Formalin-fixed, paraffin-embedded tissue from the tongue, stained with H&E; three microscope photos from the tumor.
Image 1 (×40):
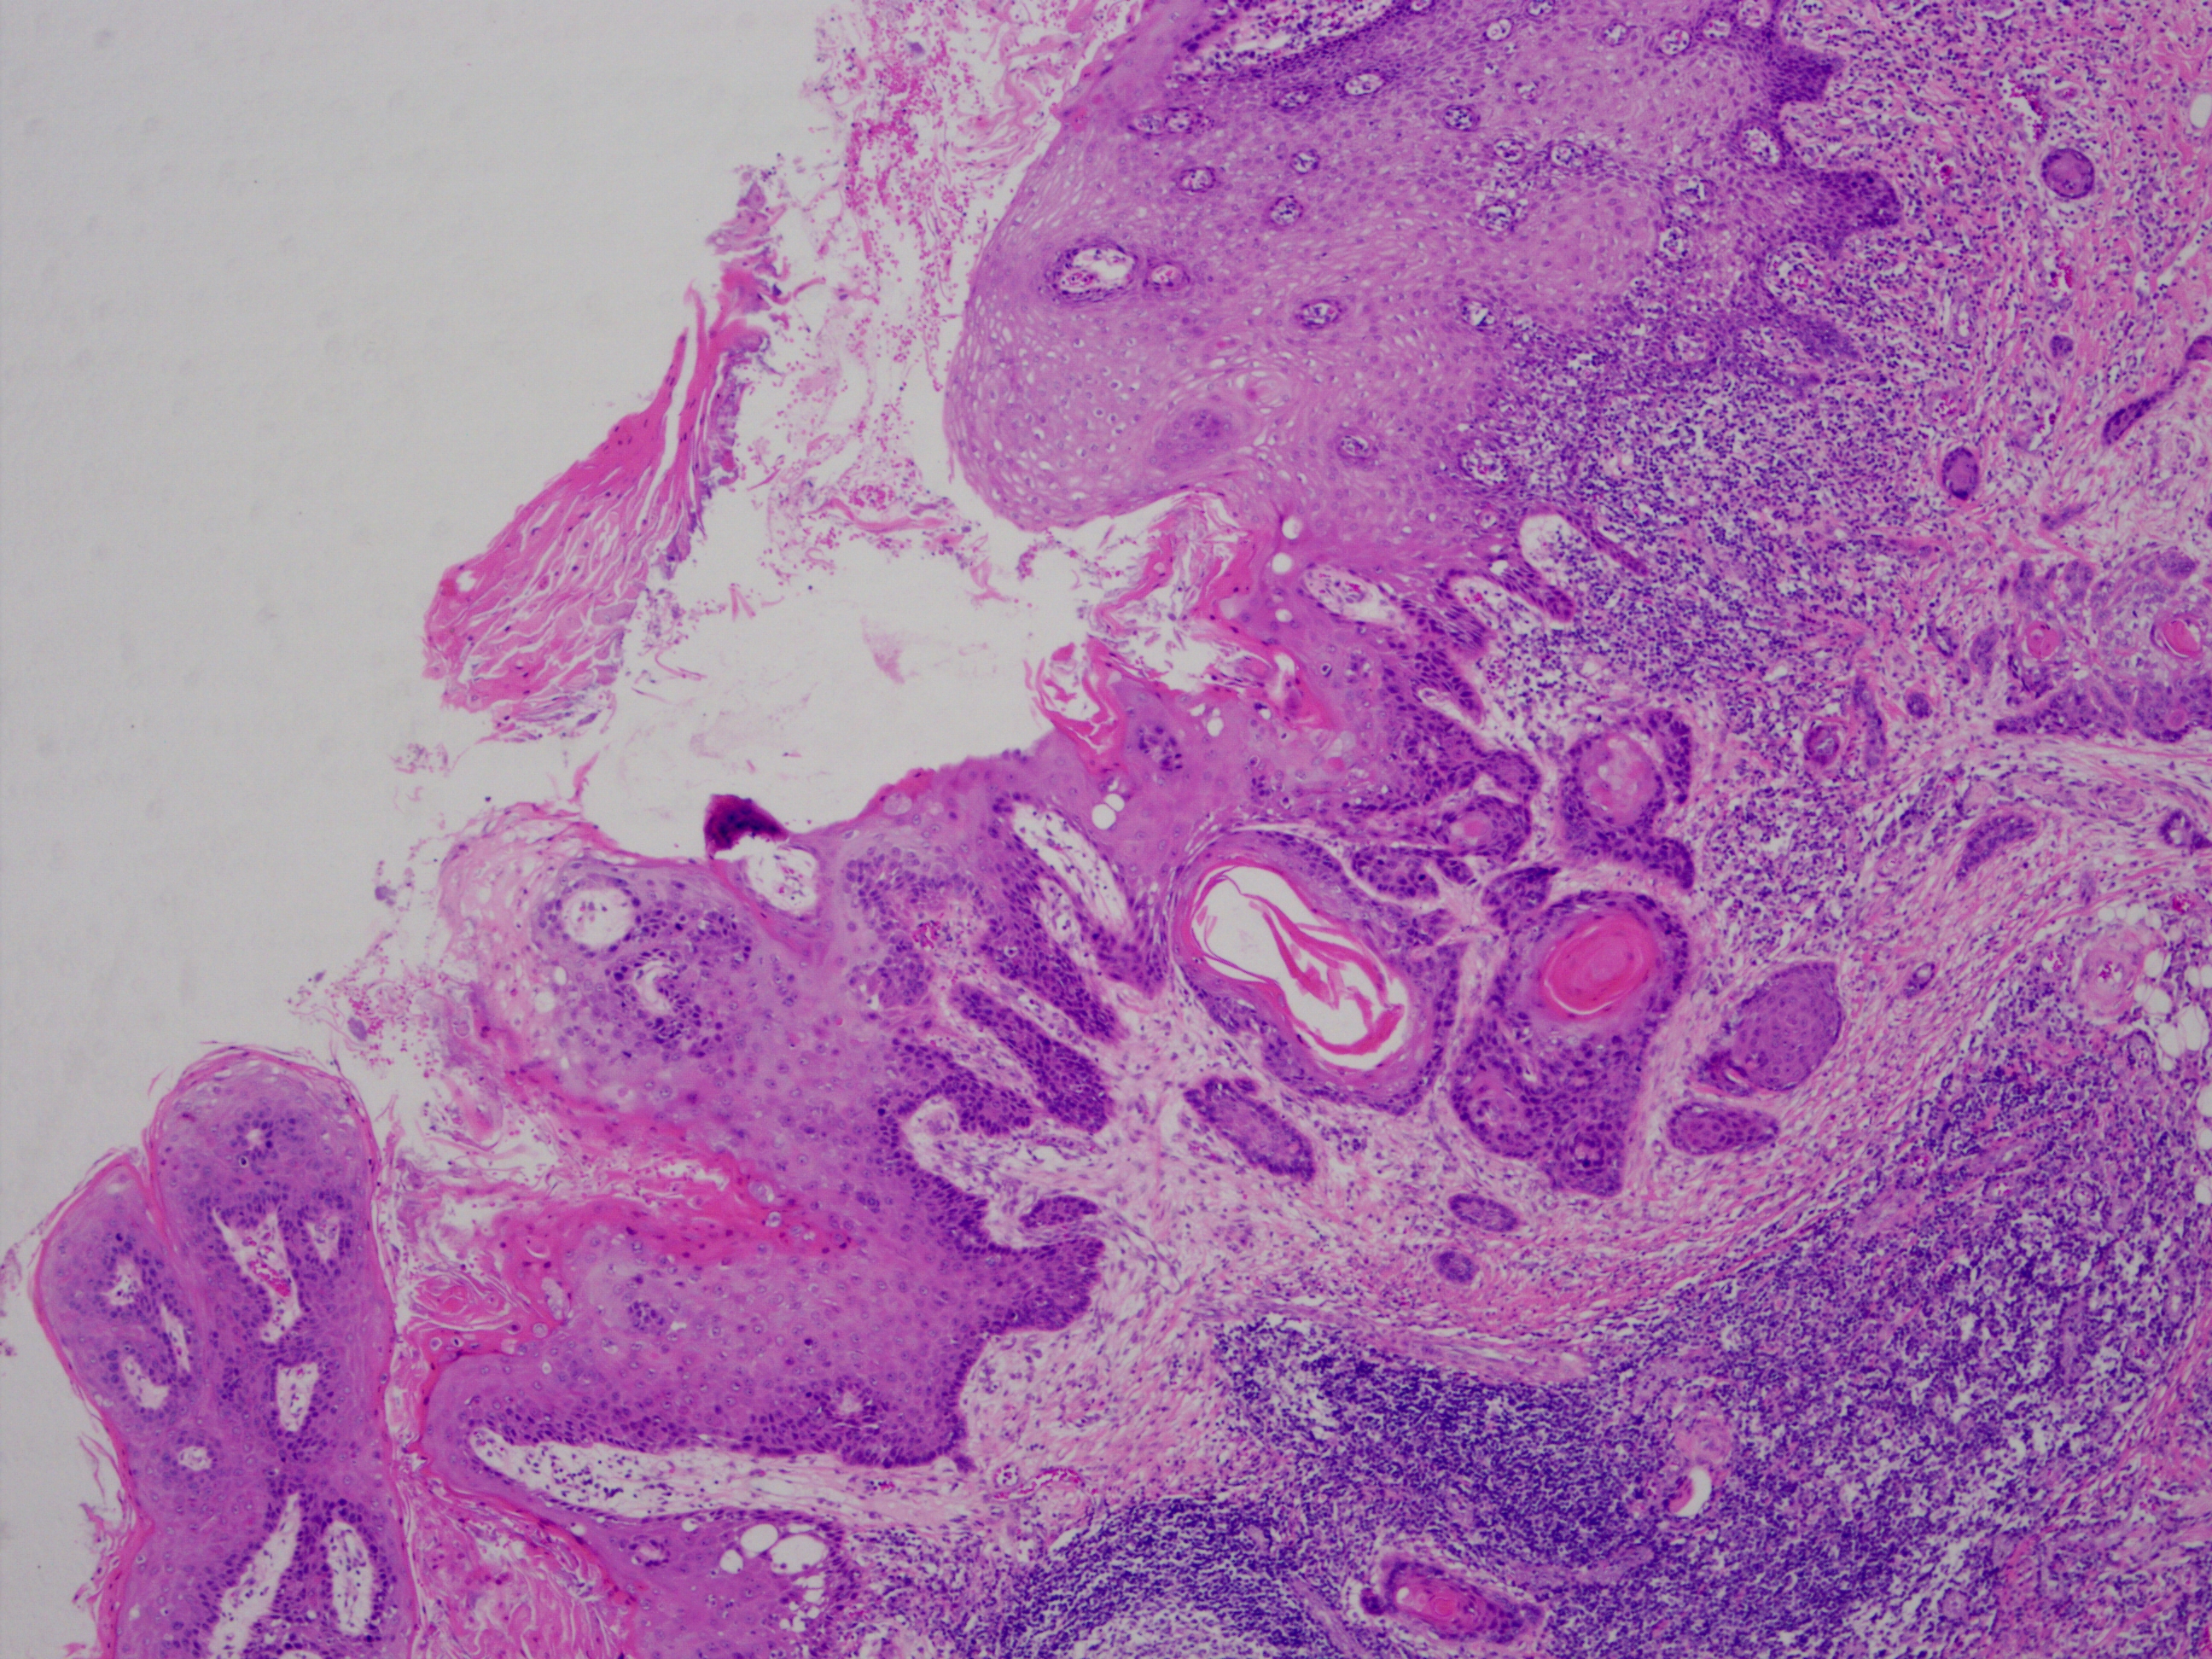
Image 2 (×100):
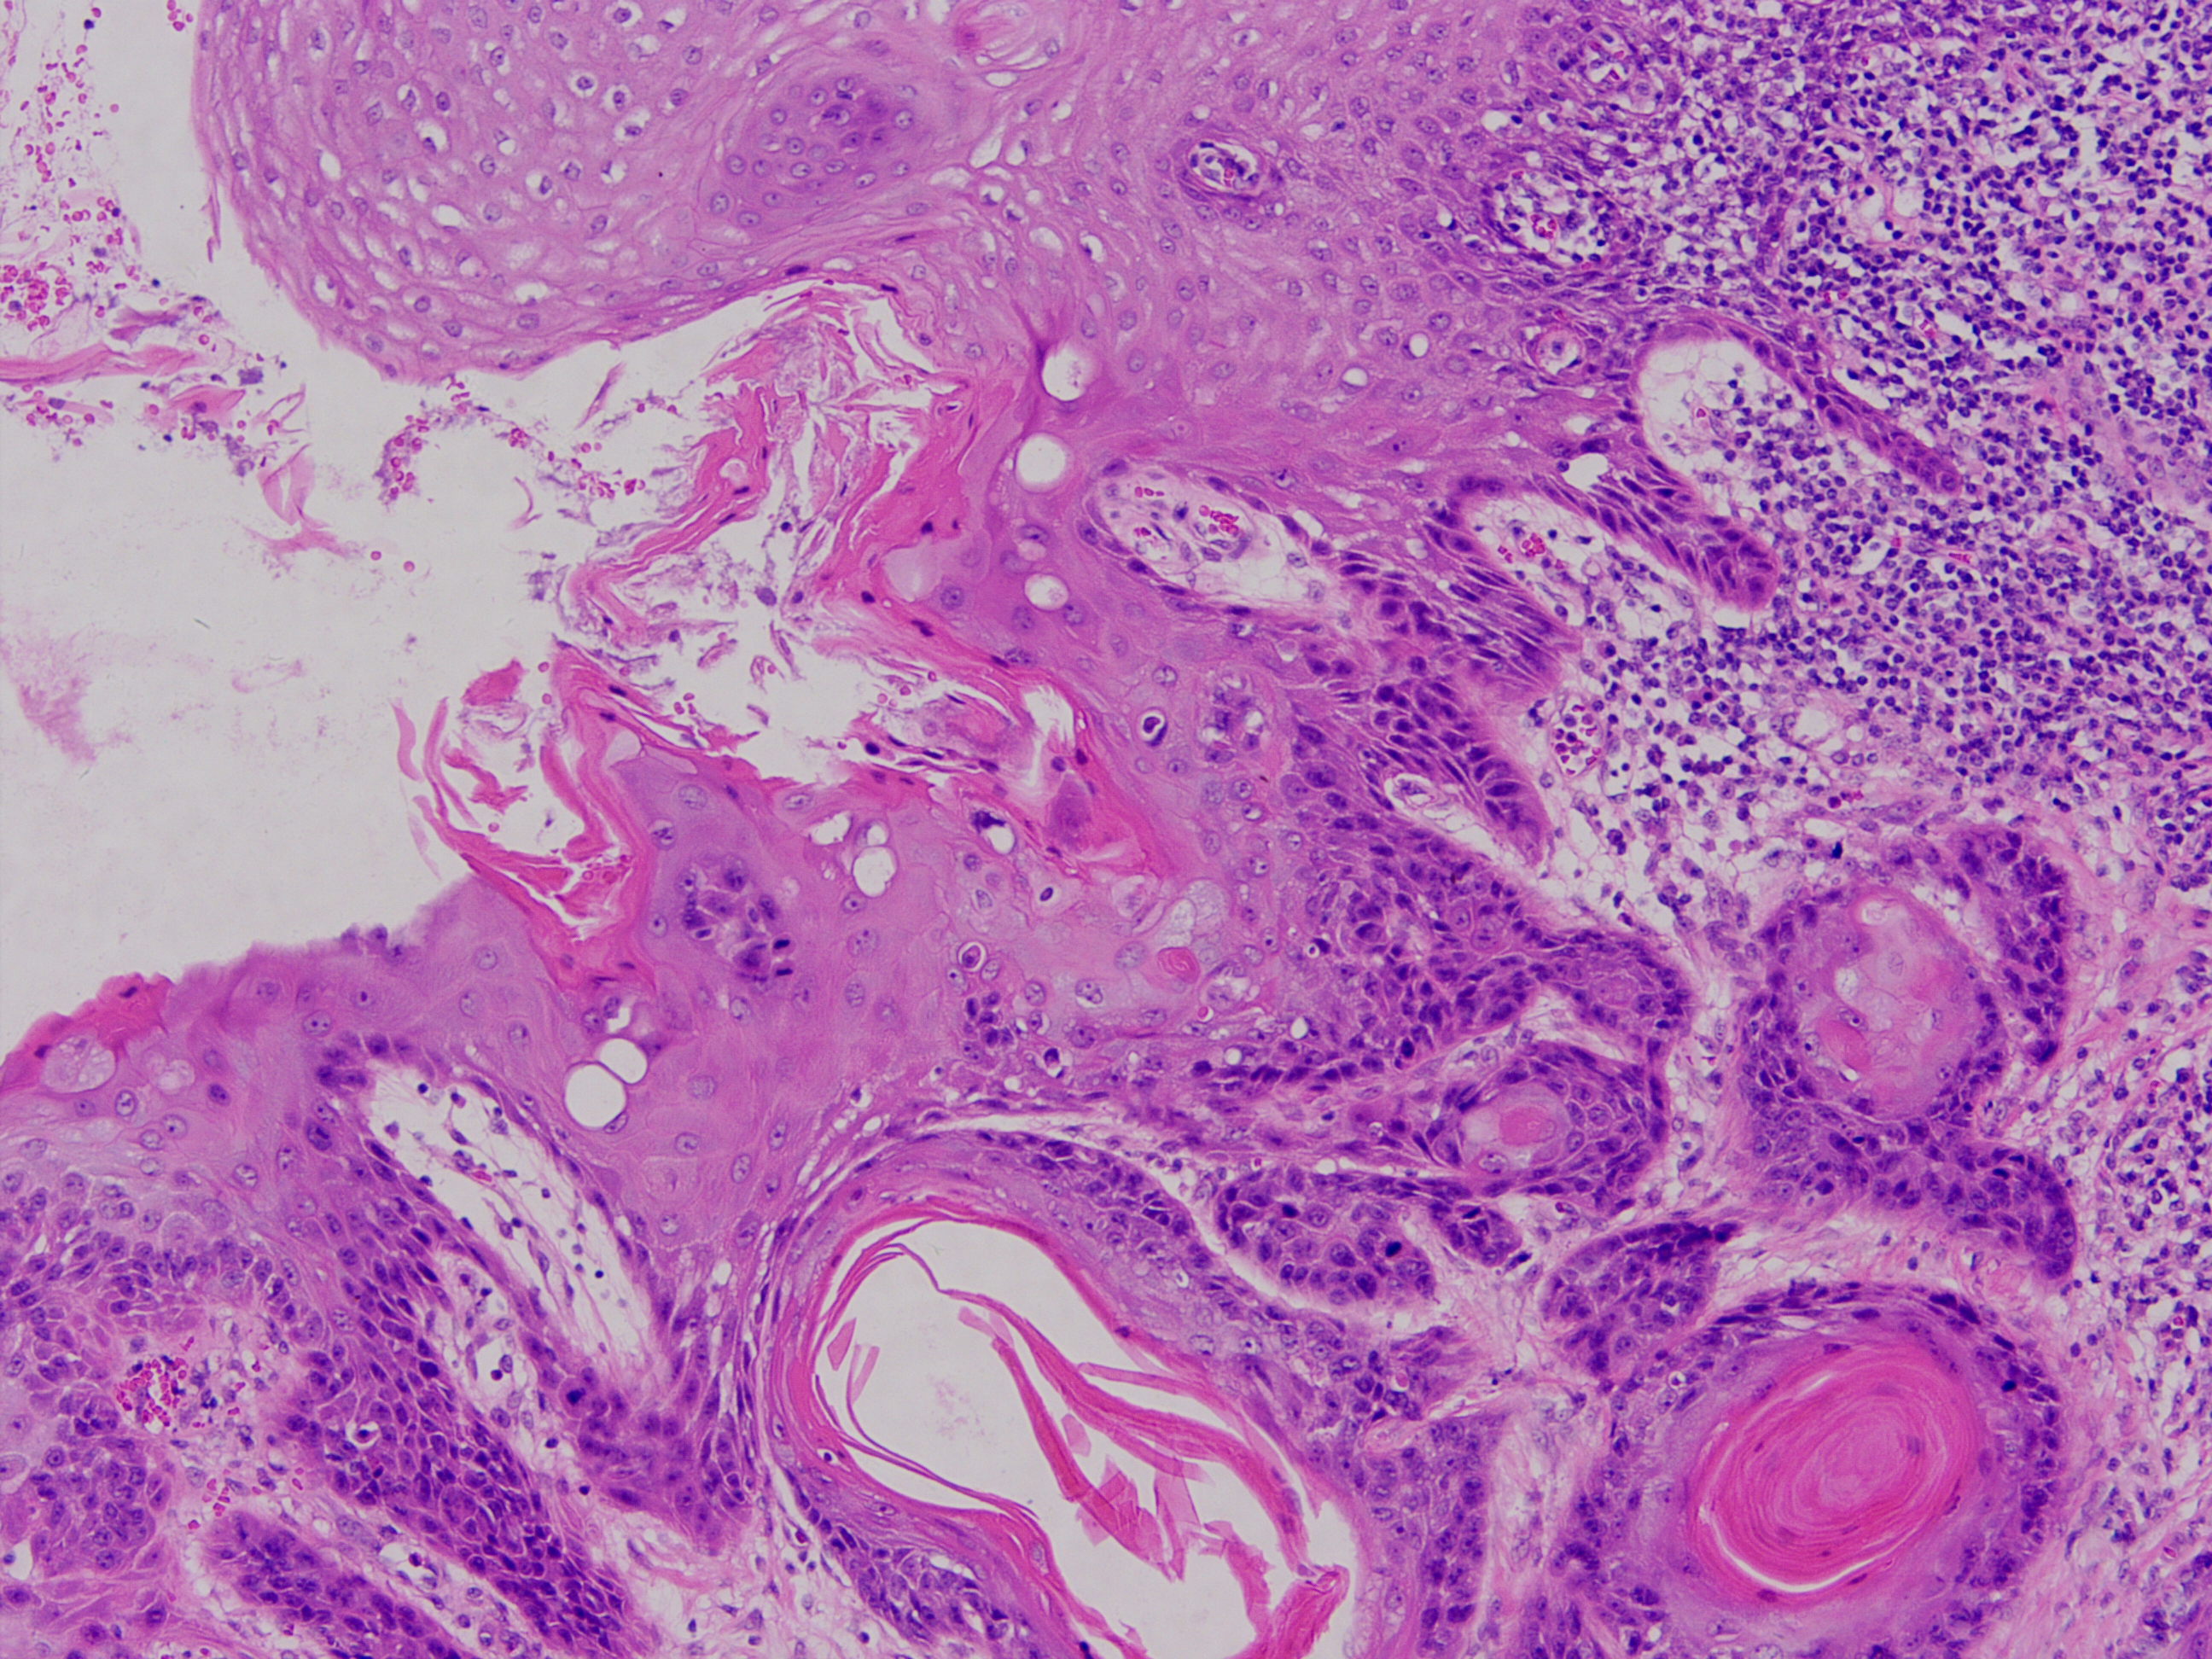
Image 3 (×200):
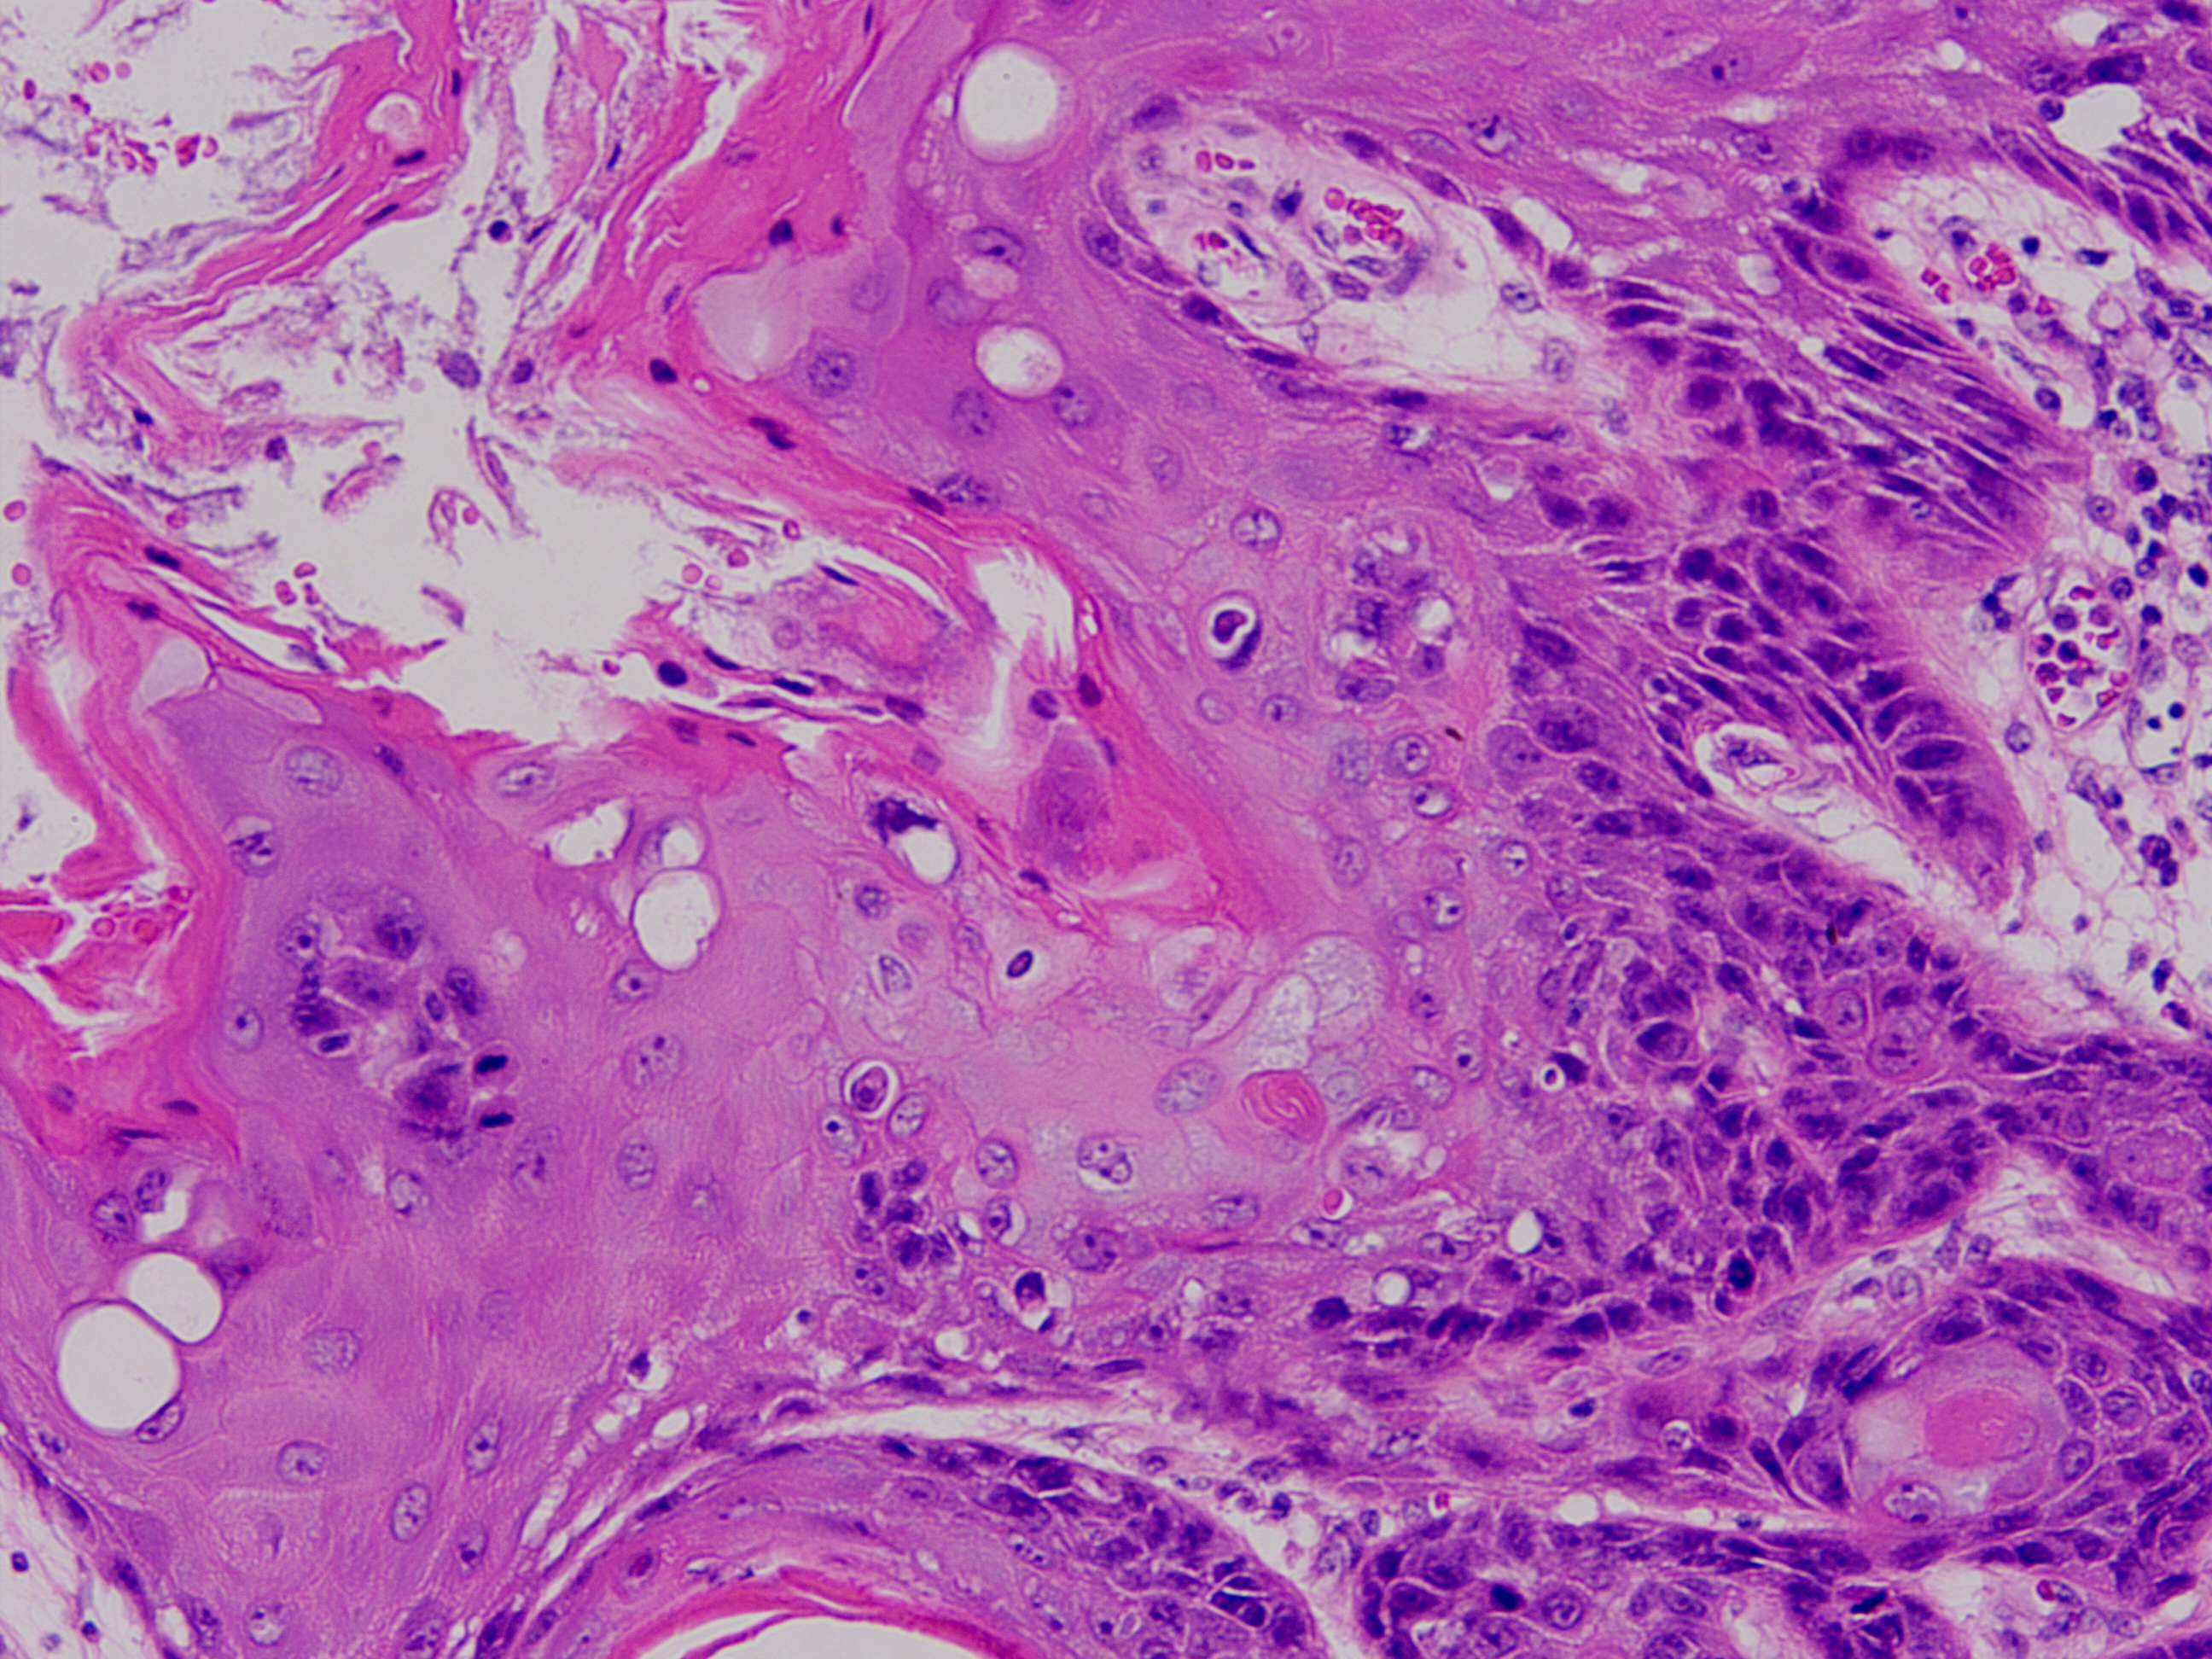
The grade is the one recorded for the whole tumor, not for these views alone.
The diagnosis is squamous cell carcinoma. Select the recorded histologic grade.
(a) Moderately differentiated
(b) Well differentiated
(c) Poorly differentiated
Well differentiated (option b).